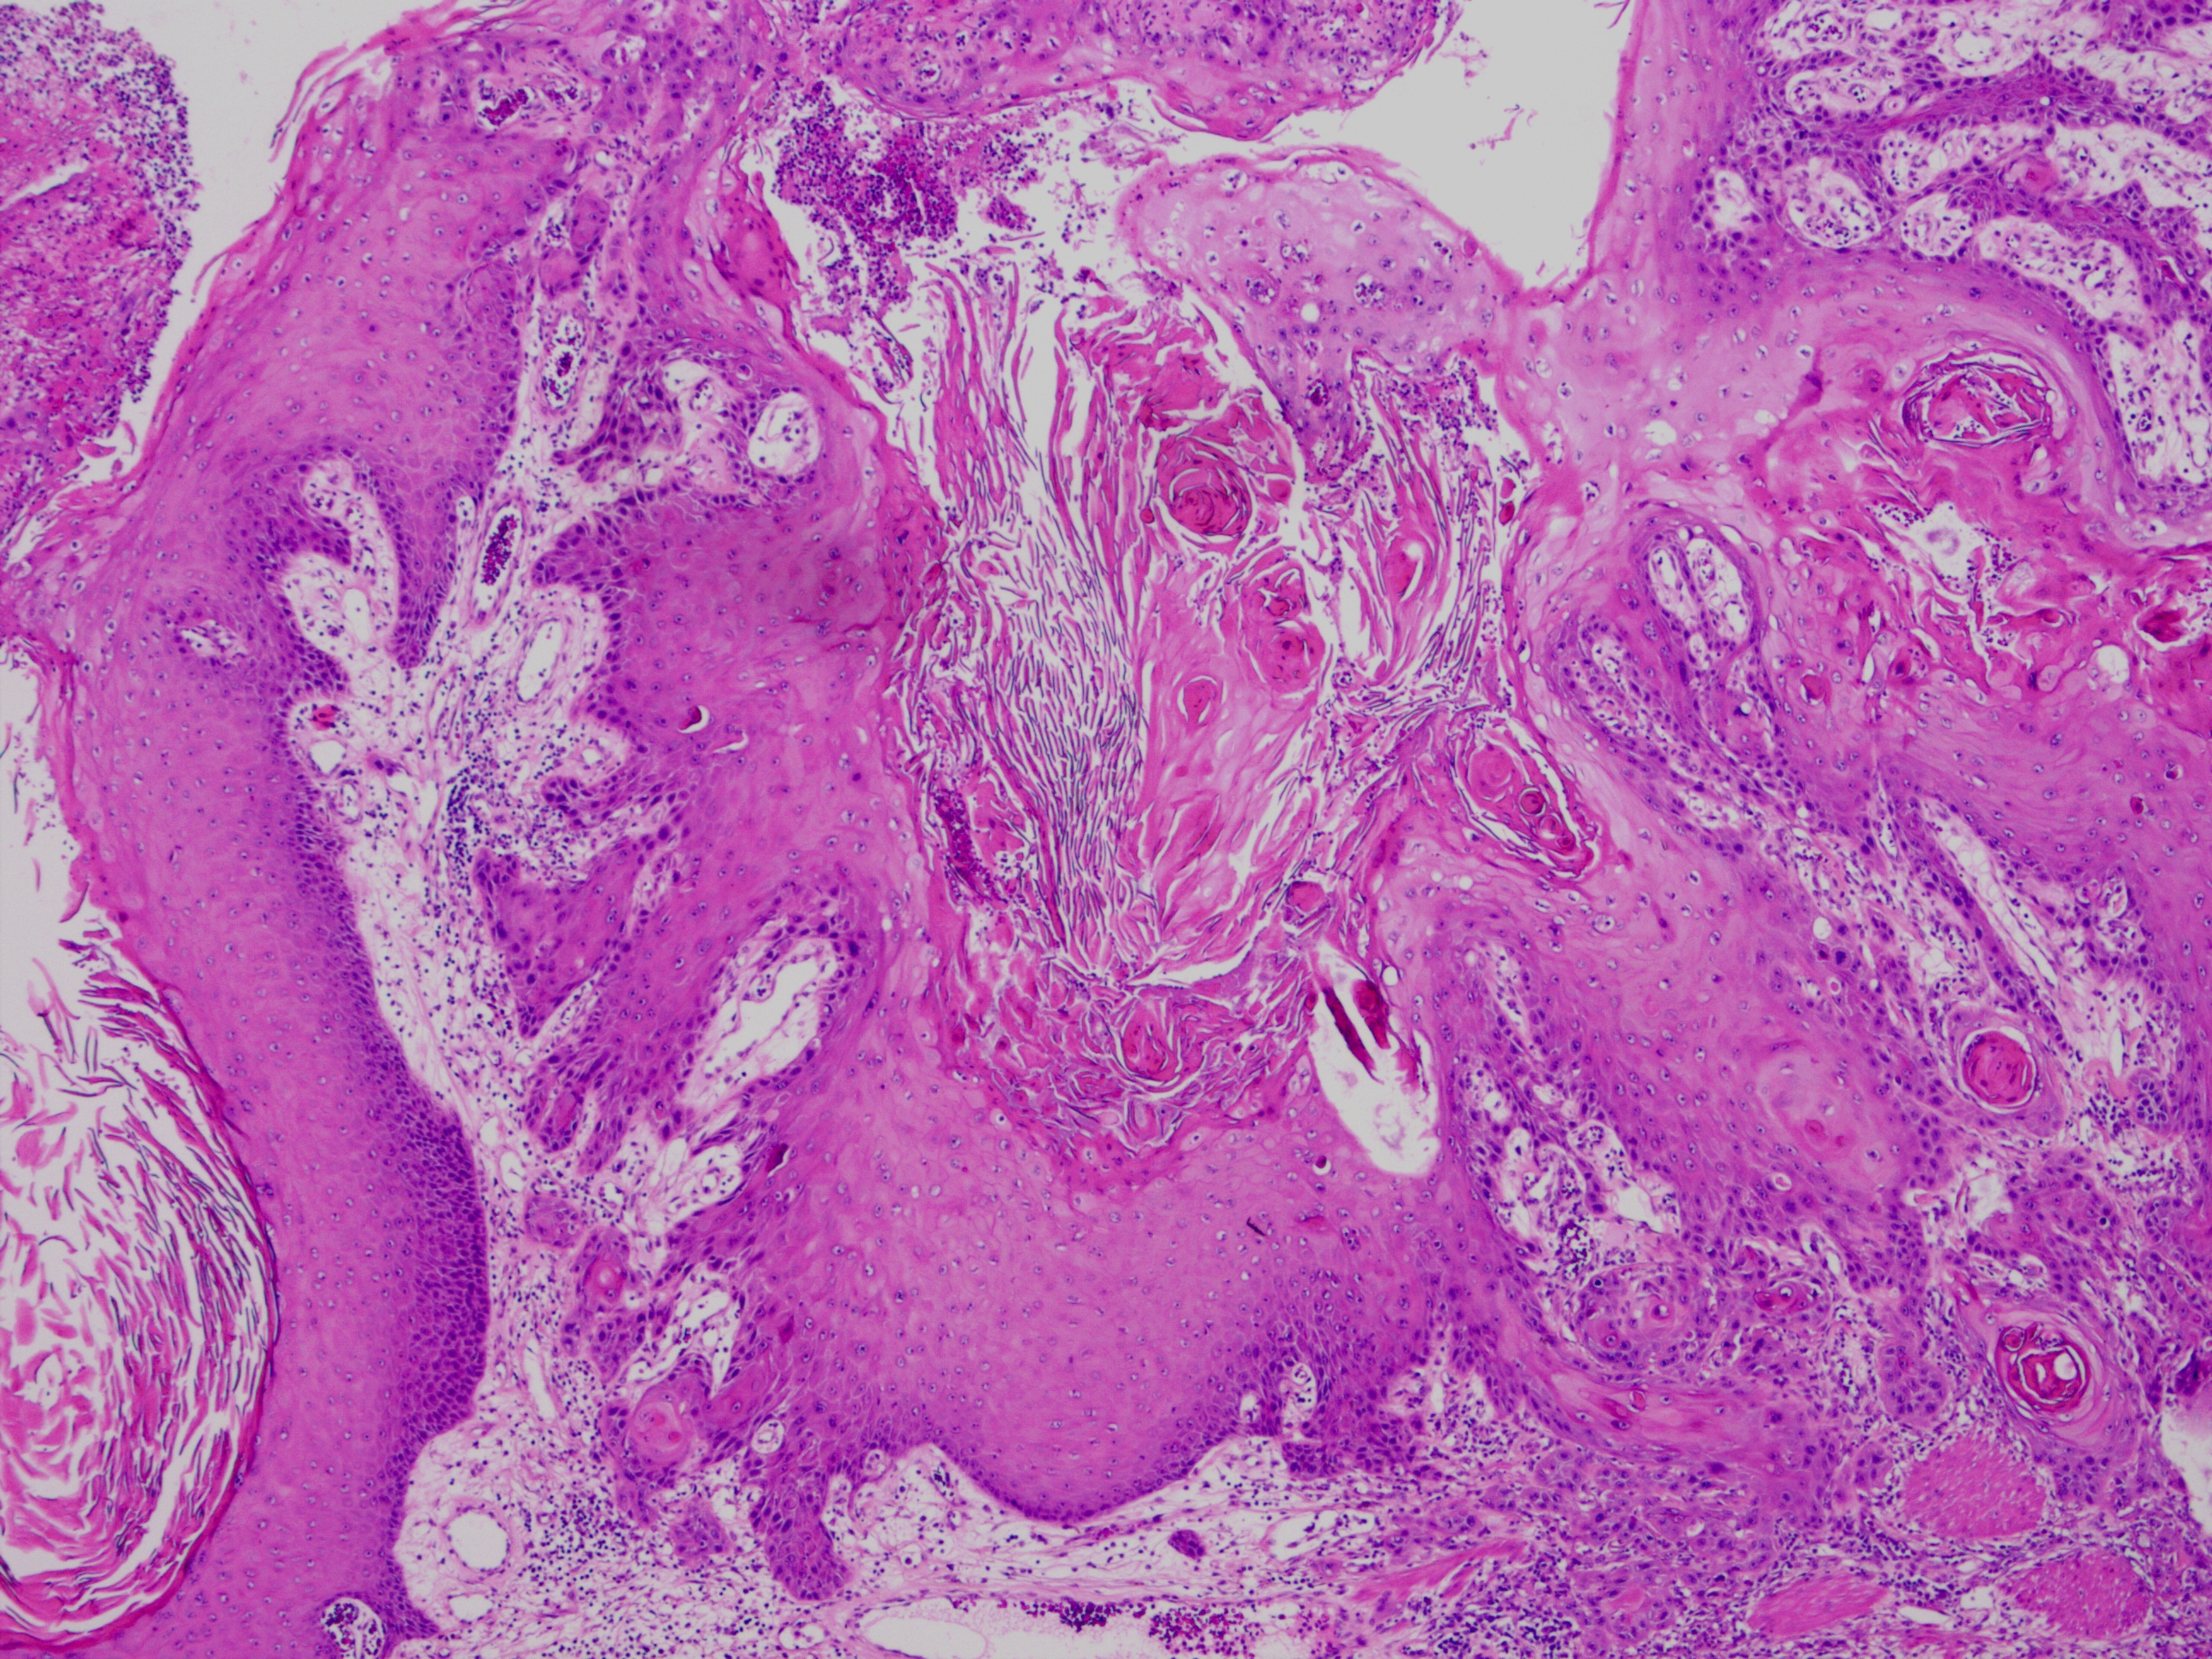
View 1: 4x objective.
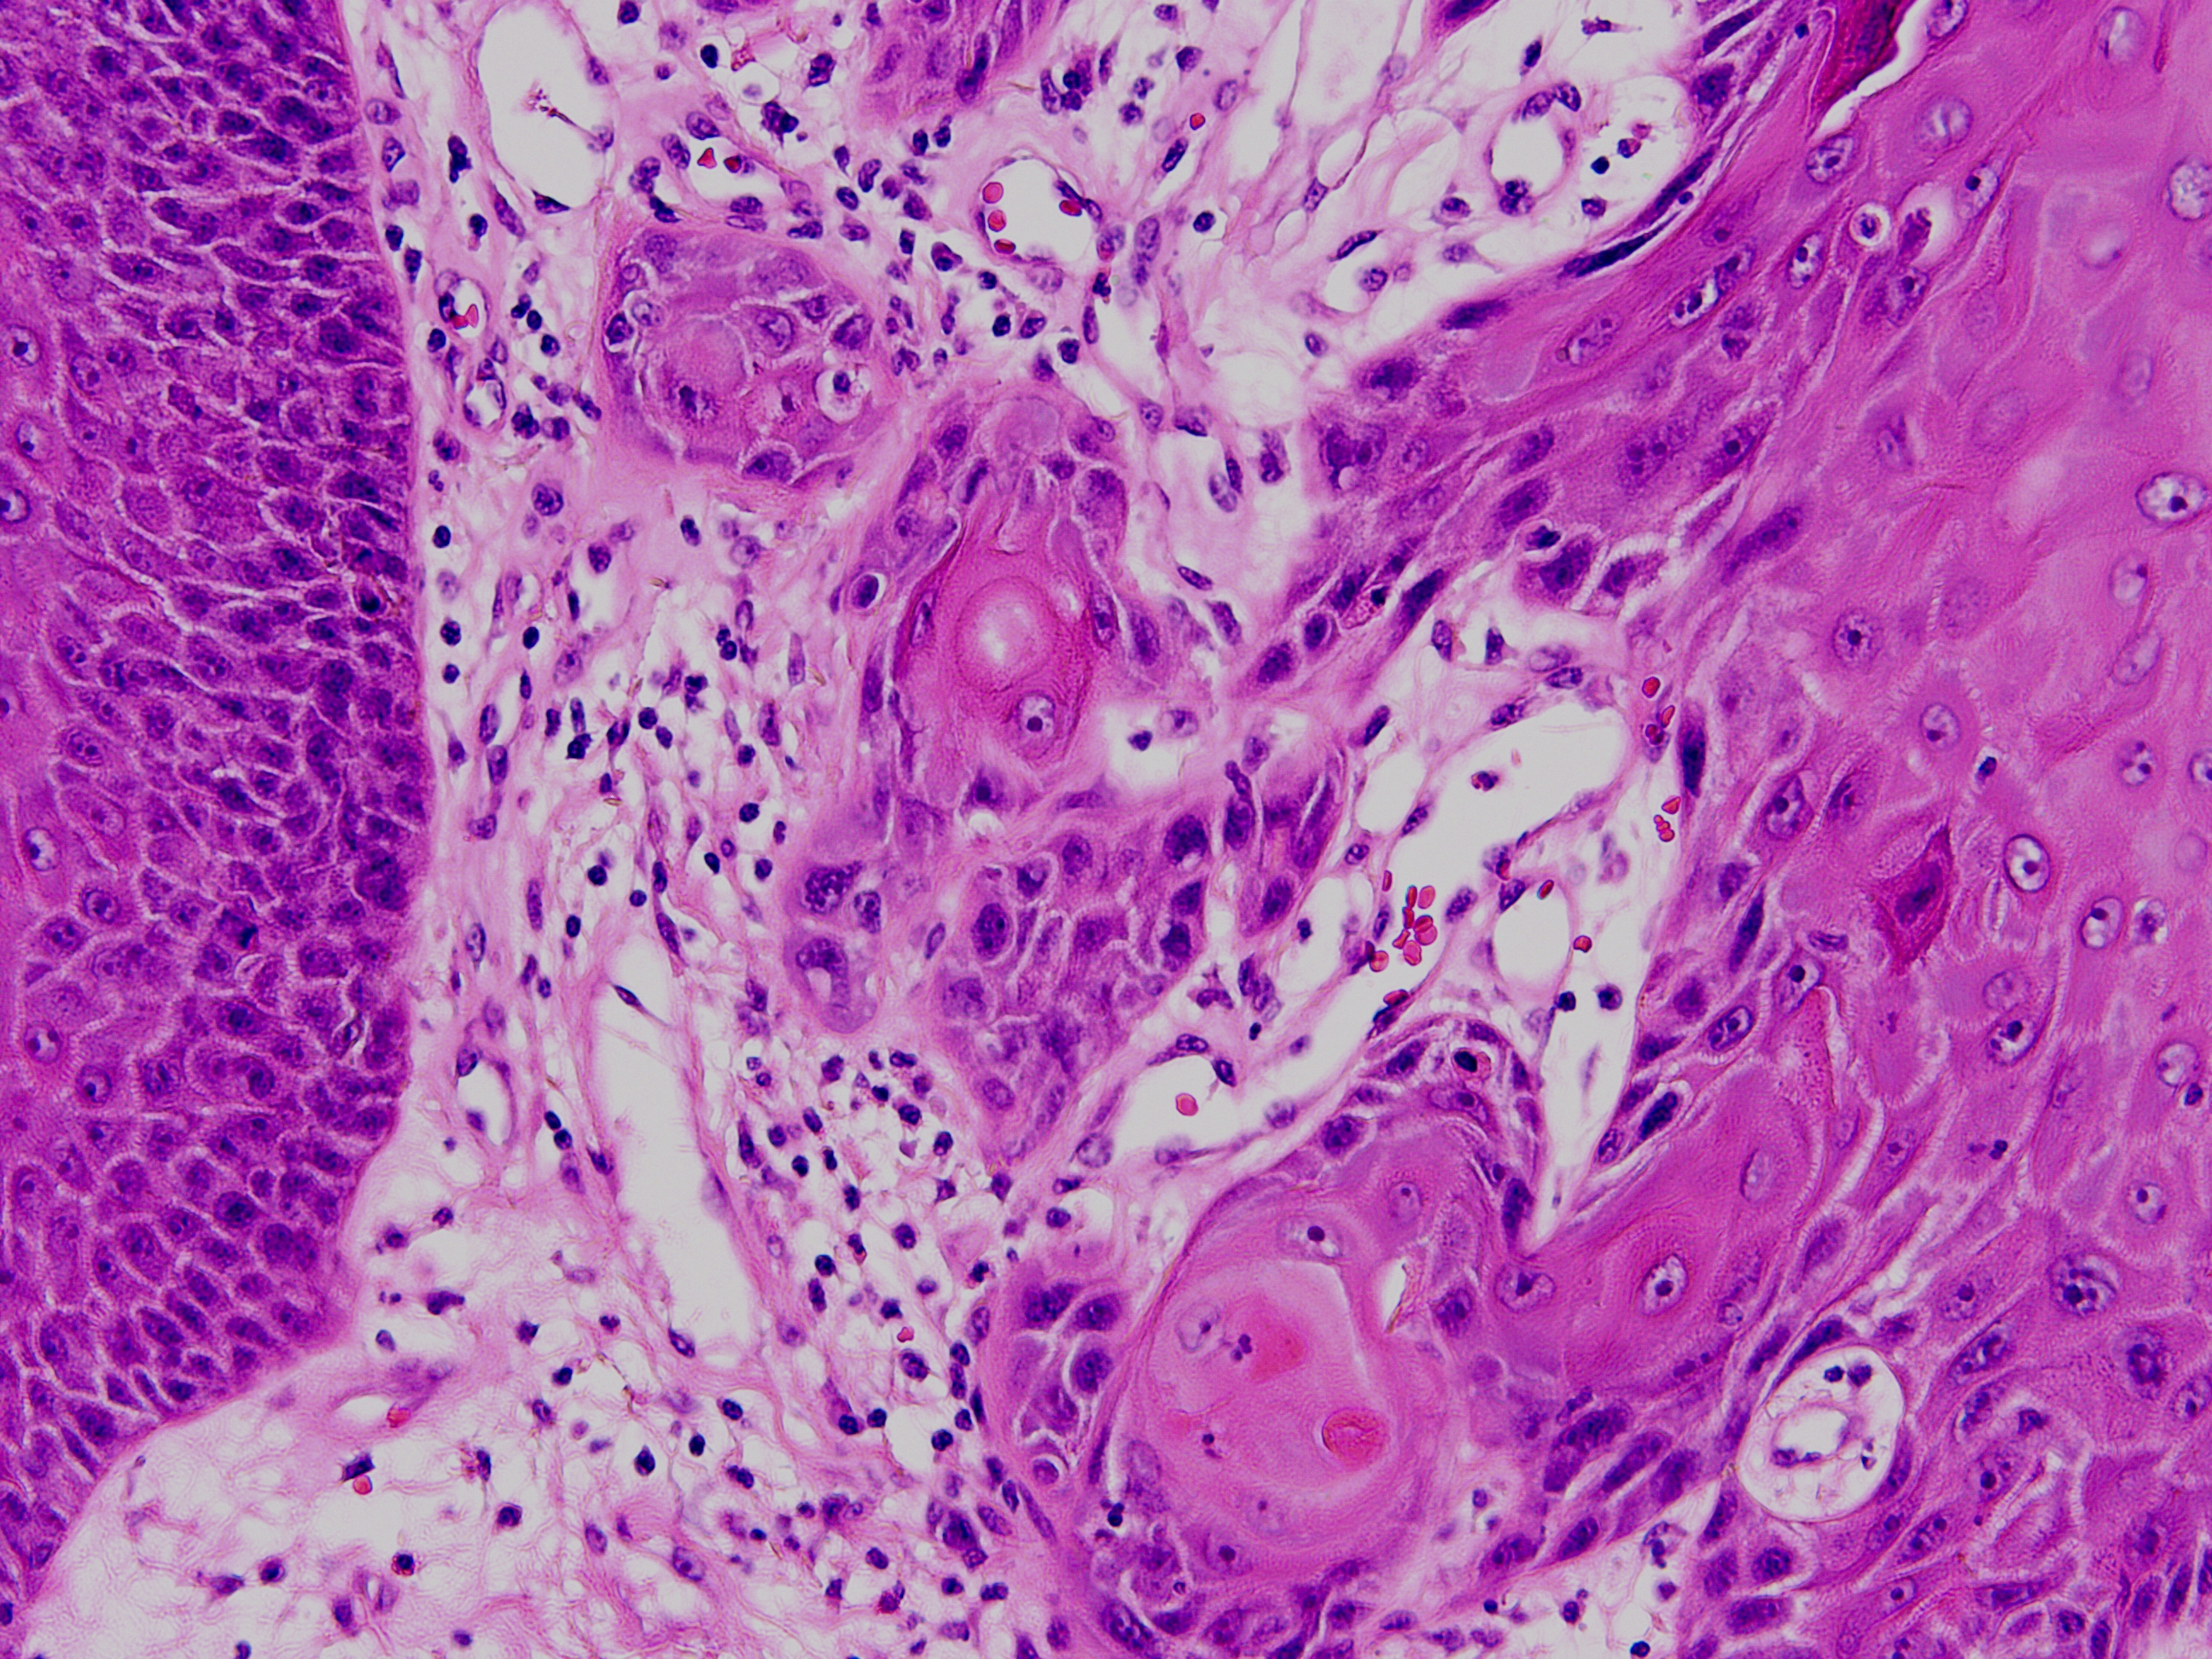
View 2: 20x objective.
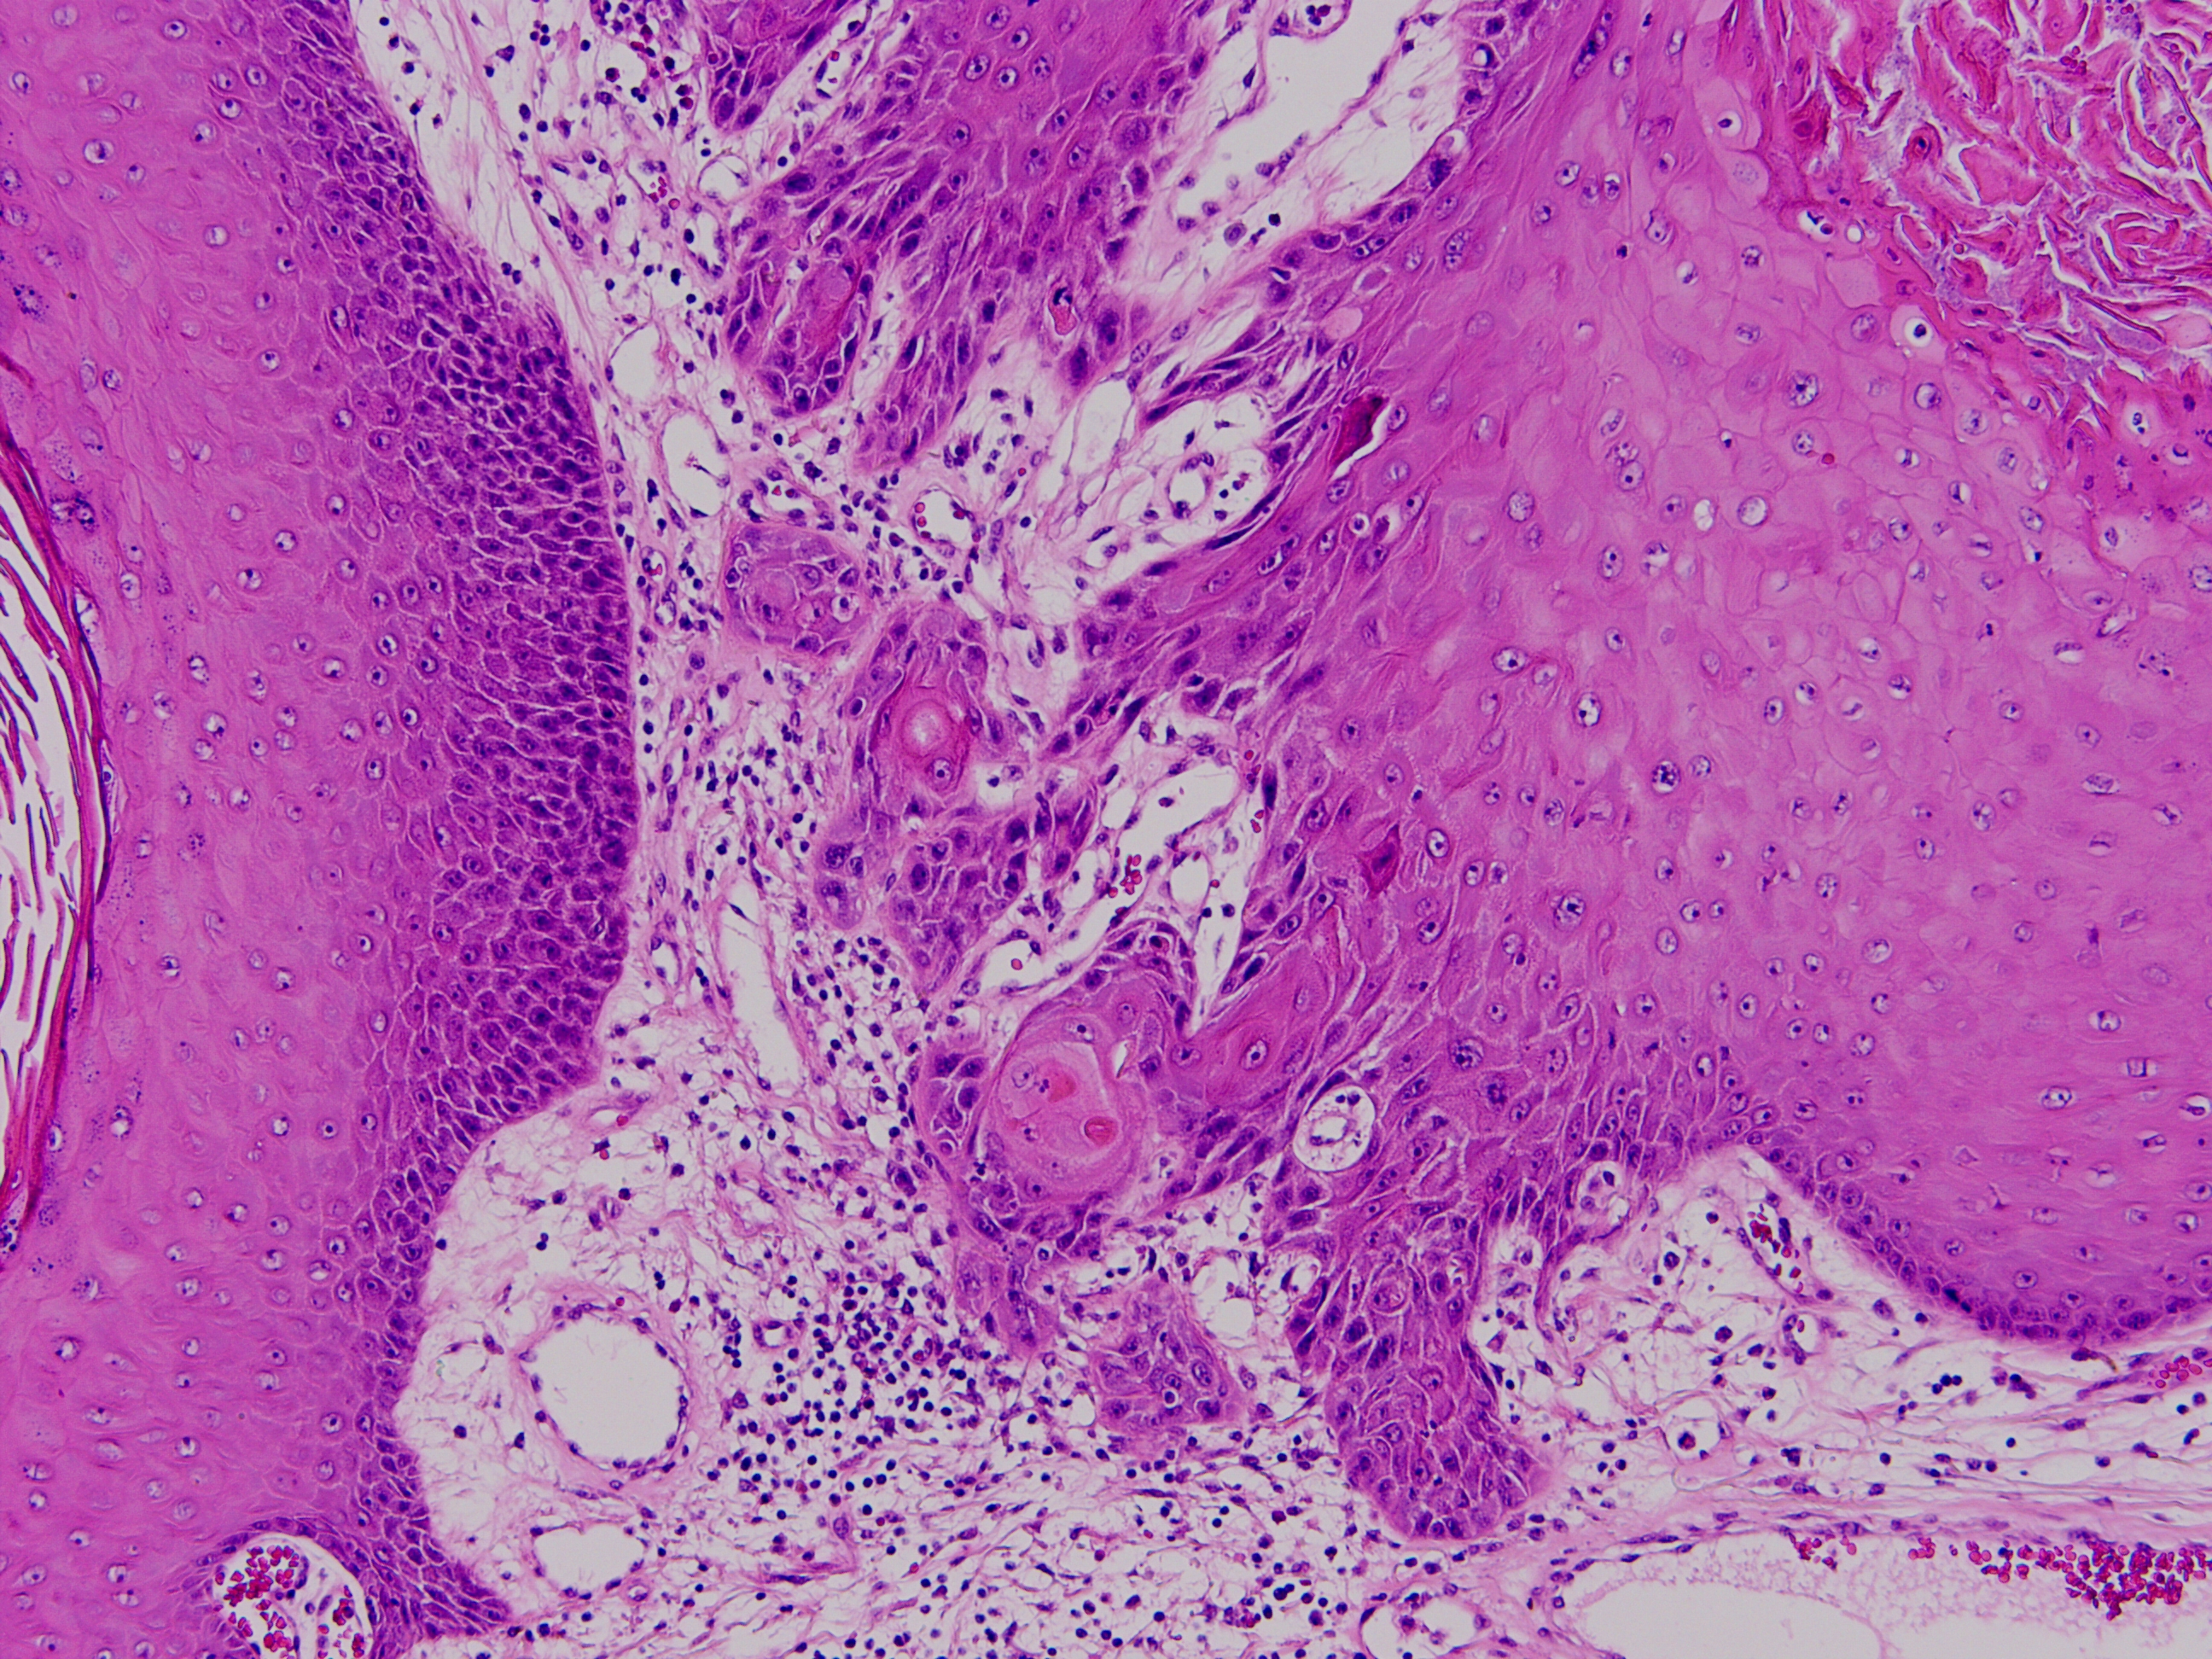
View 3: 10x objective.
Light microscopy, hematoxylin and eosin stain, tissue from the gingiva or jaw. In view is the tumor.
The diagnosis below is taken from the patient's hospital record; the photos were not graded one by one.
Diagnosis: squamous cell carcinoma
Differentiation: moderately differentiated